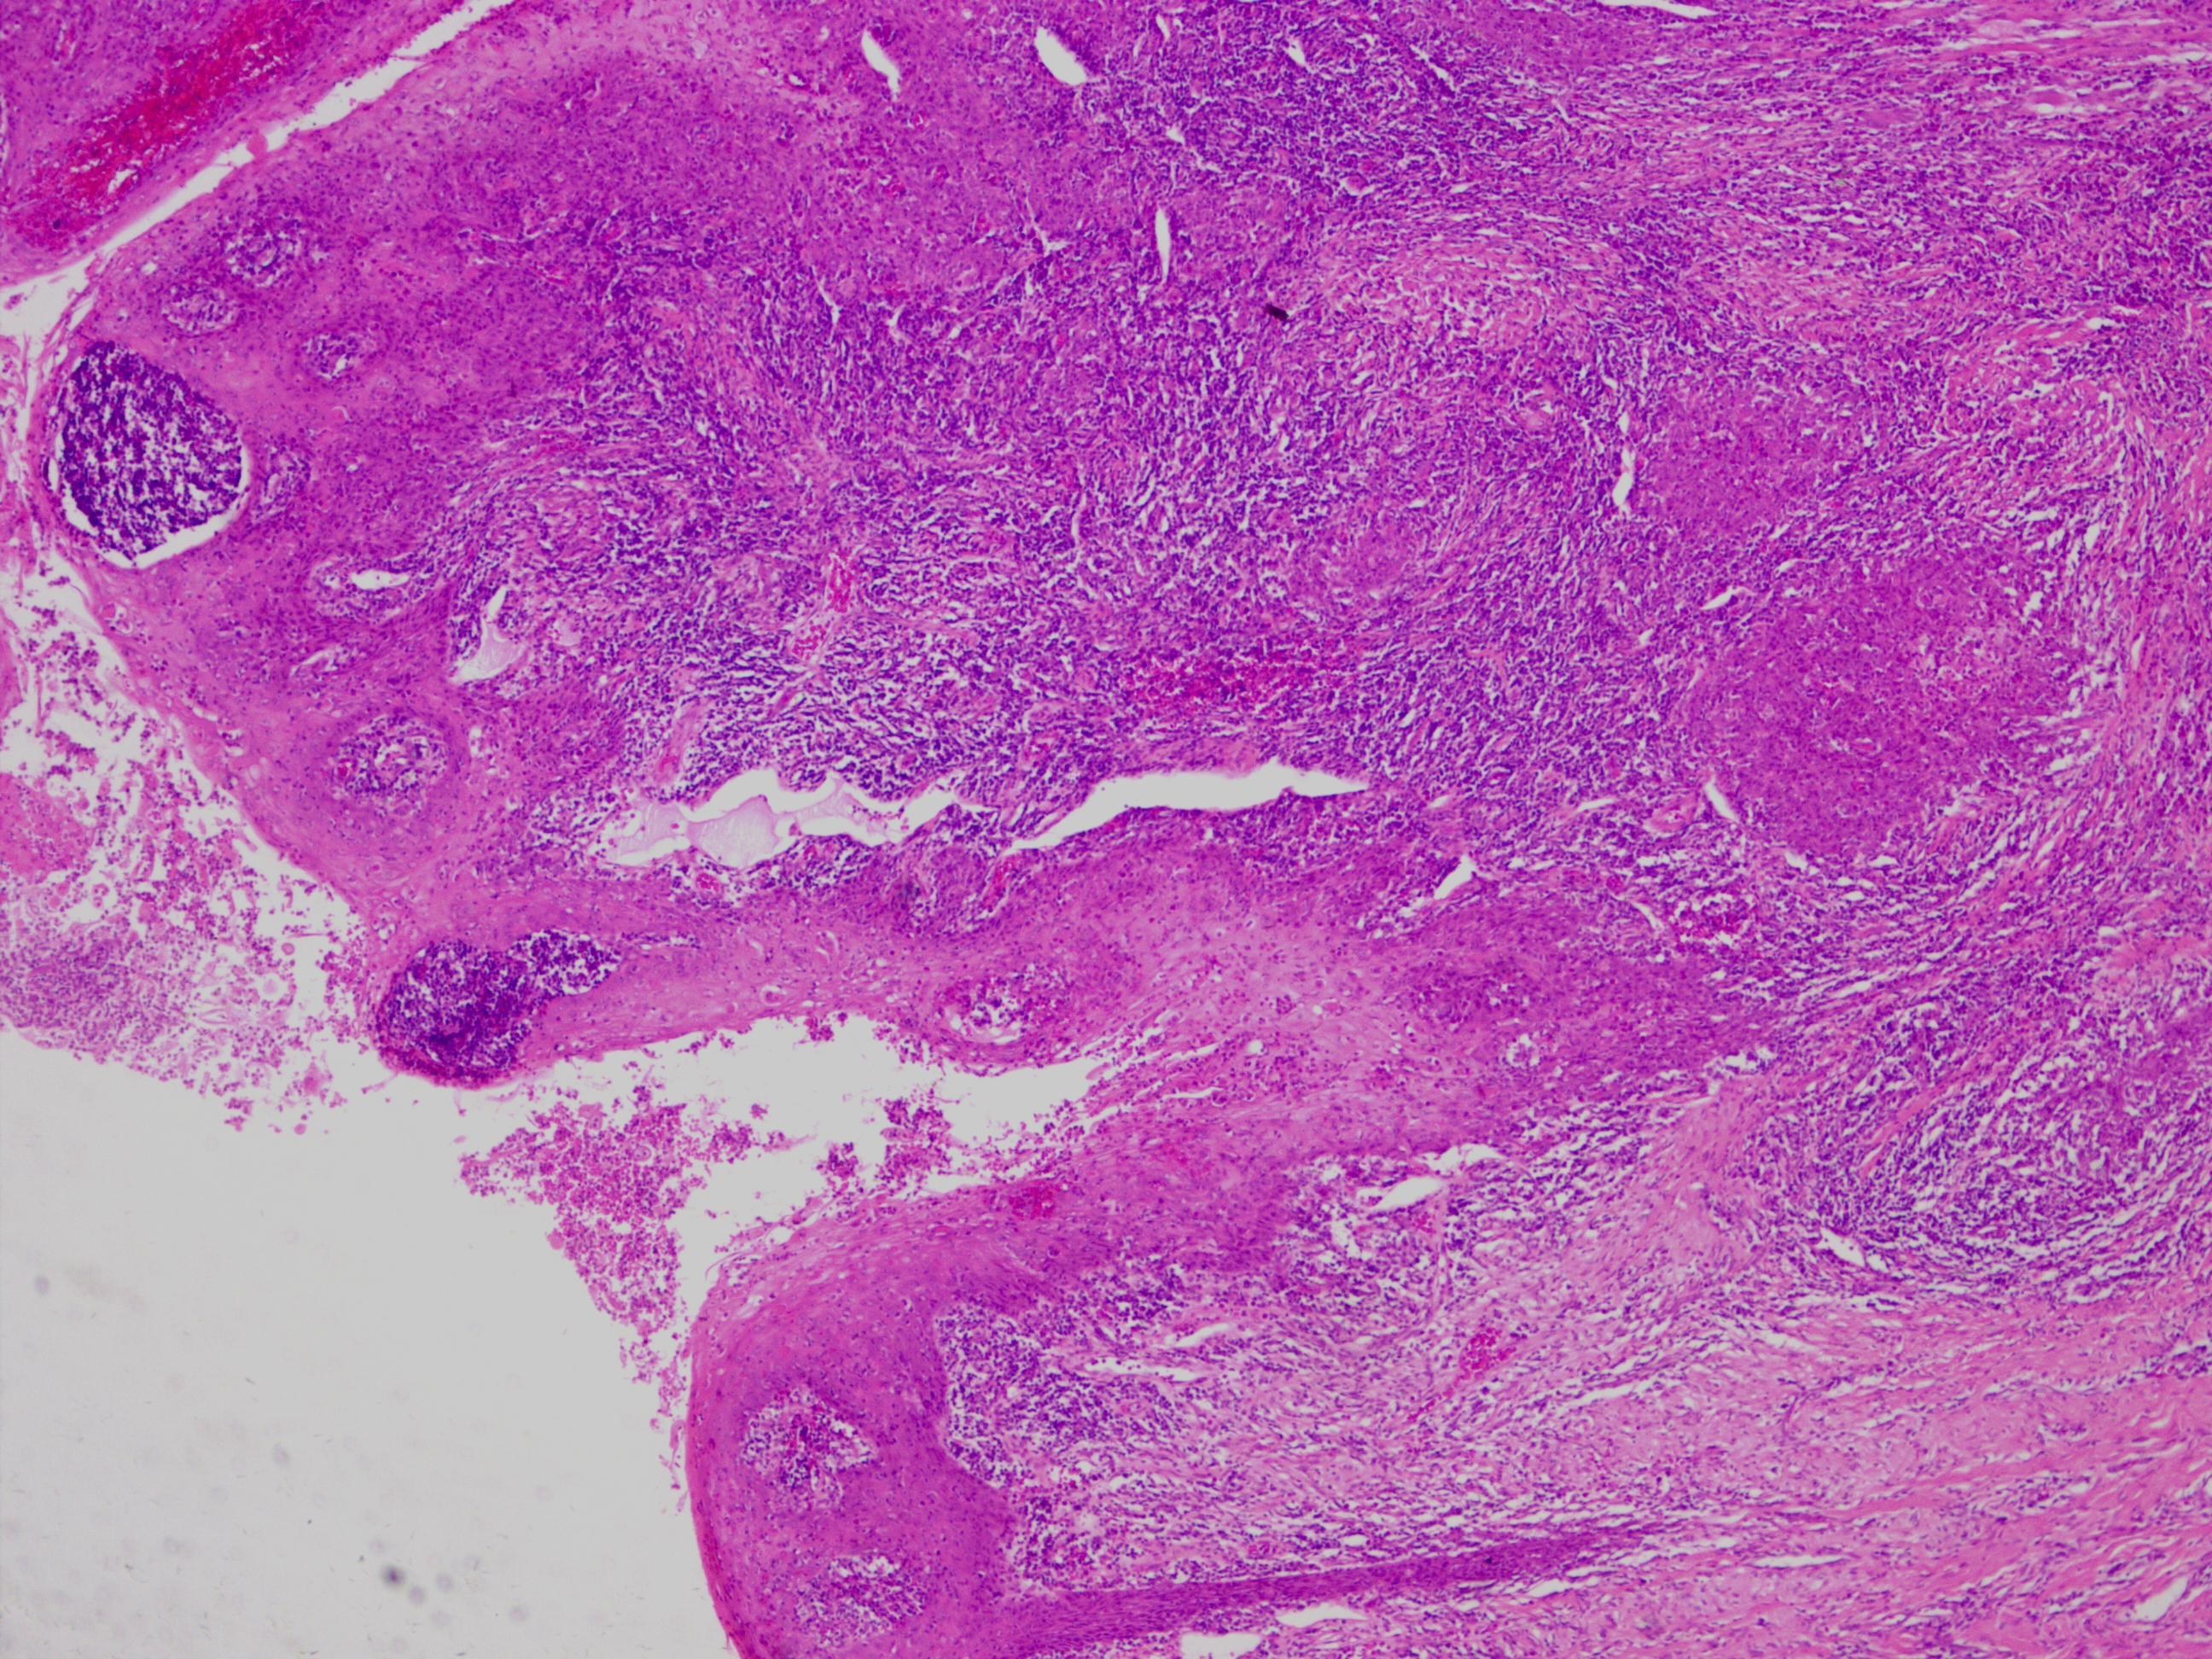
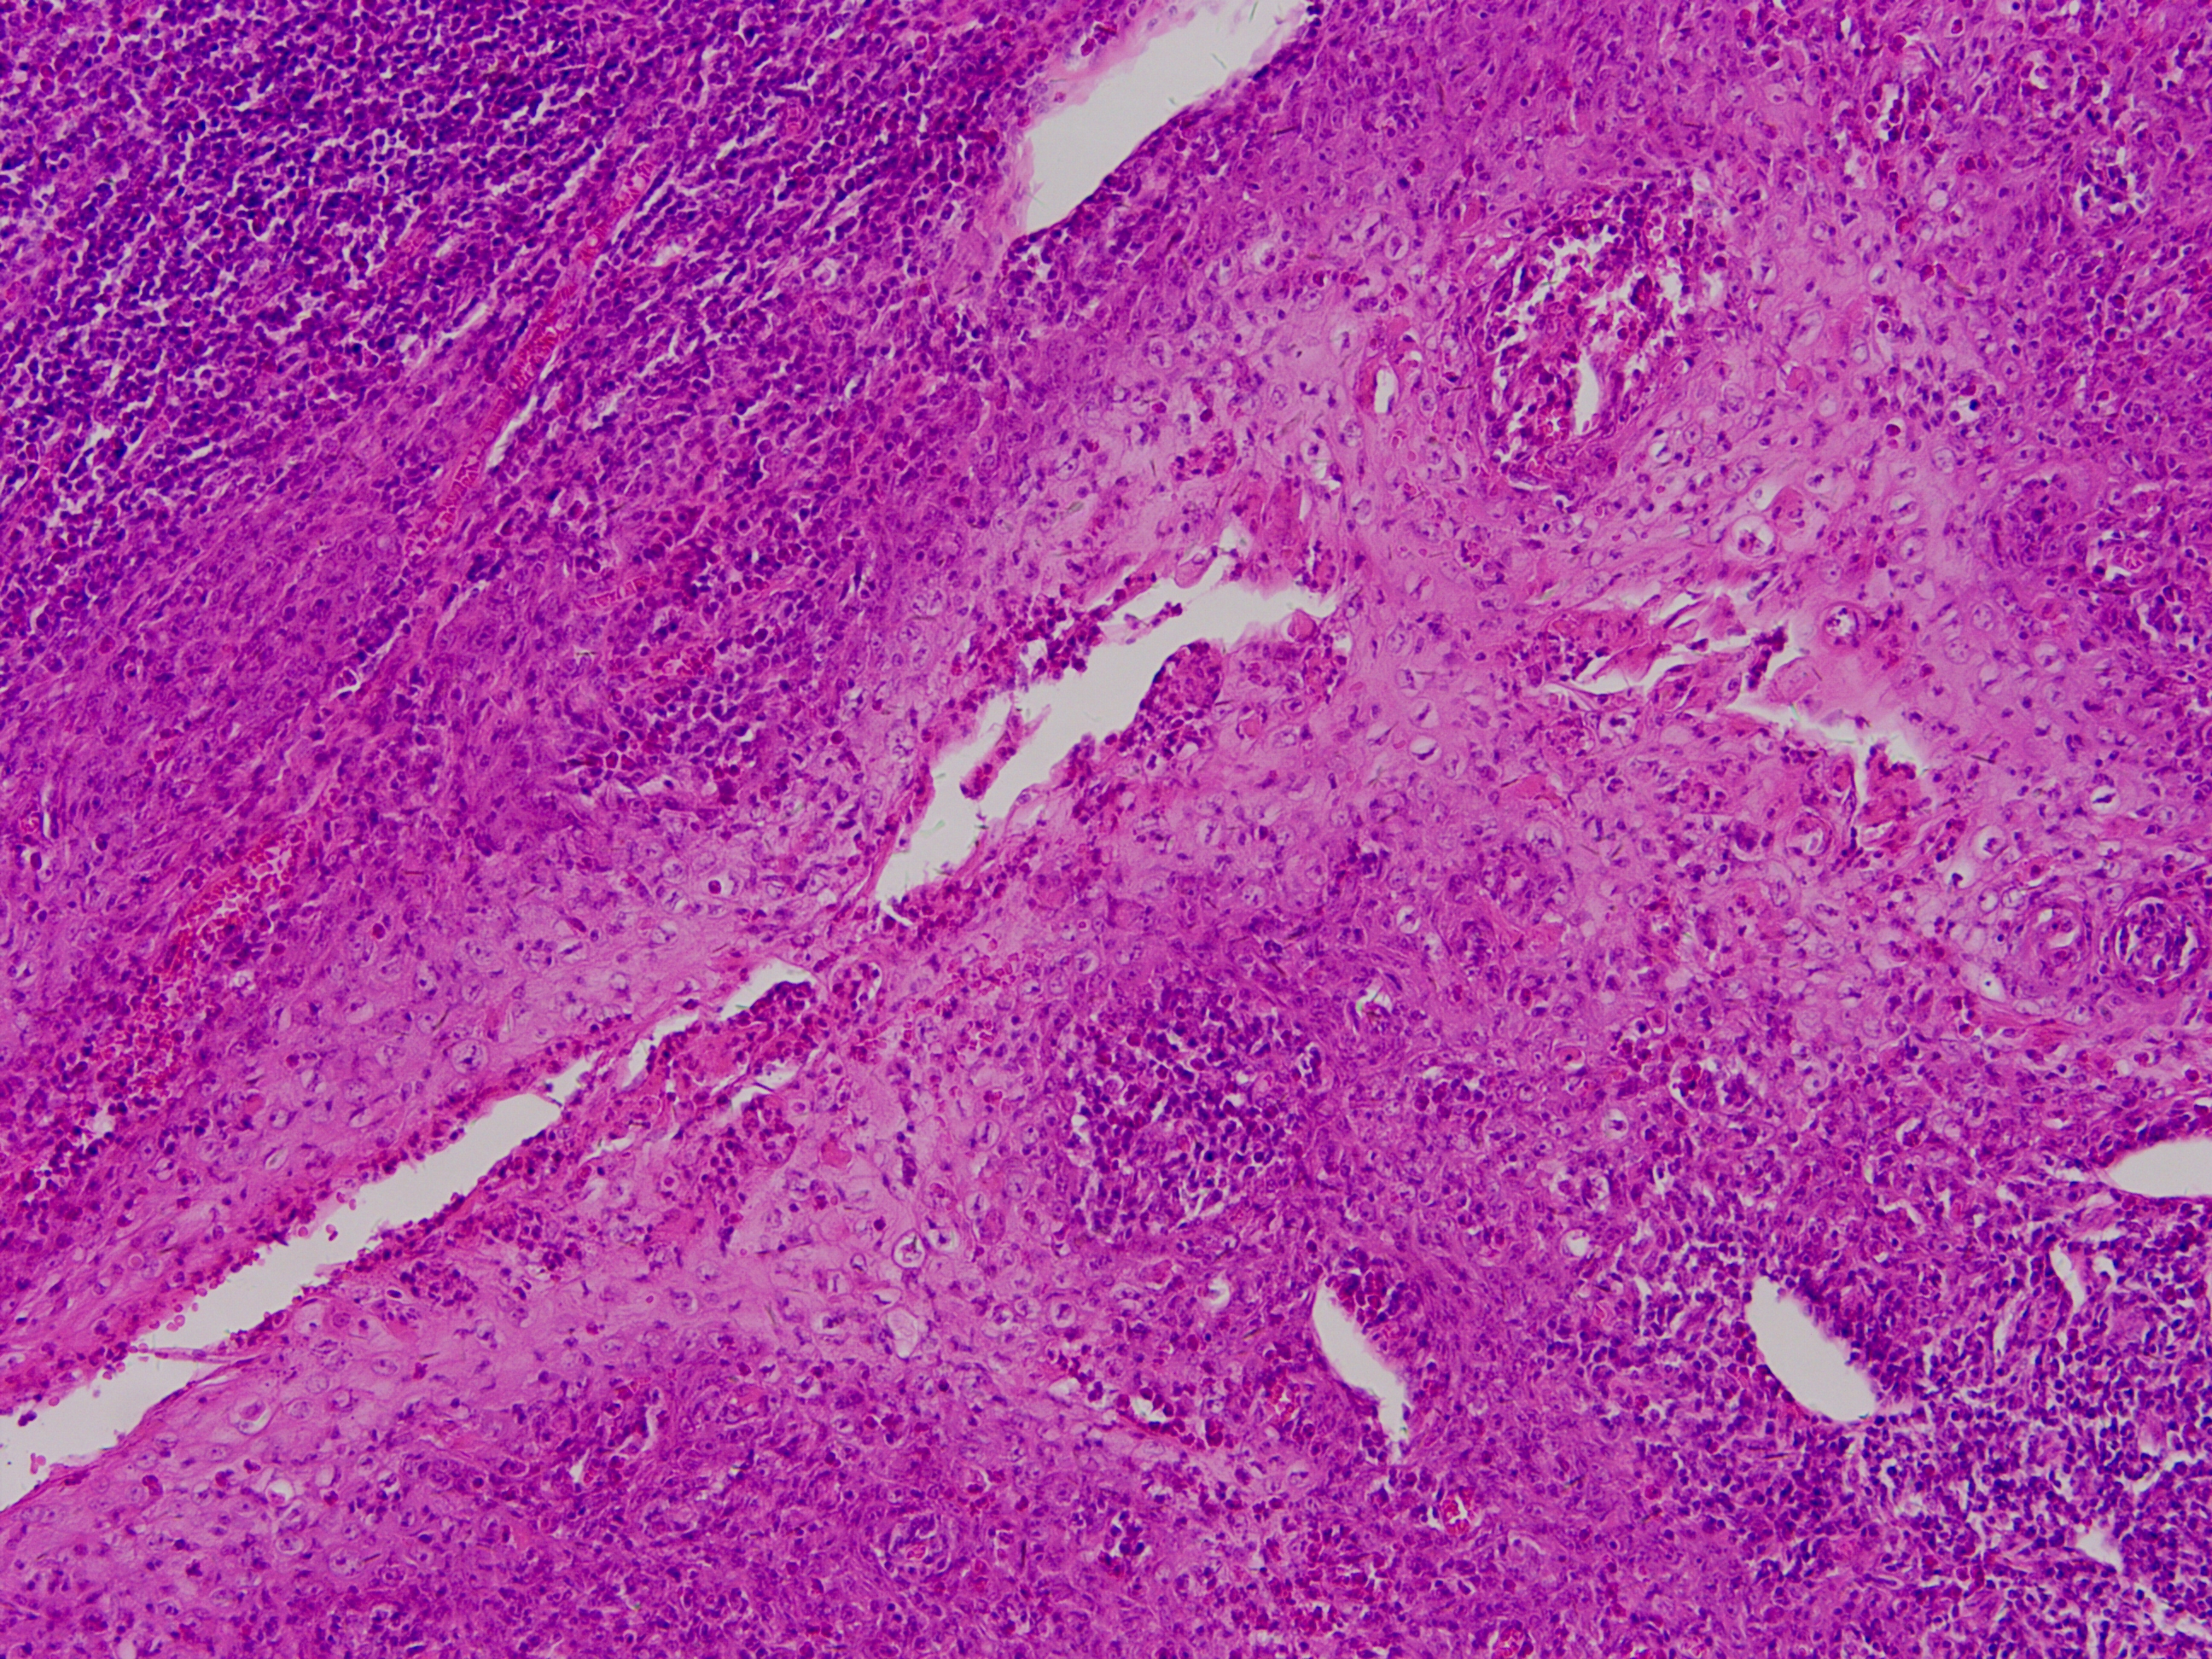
Figure 2. H&E, 10× objective.
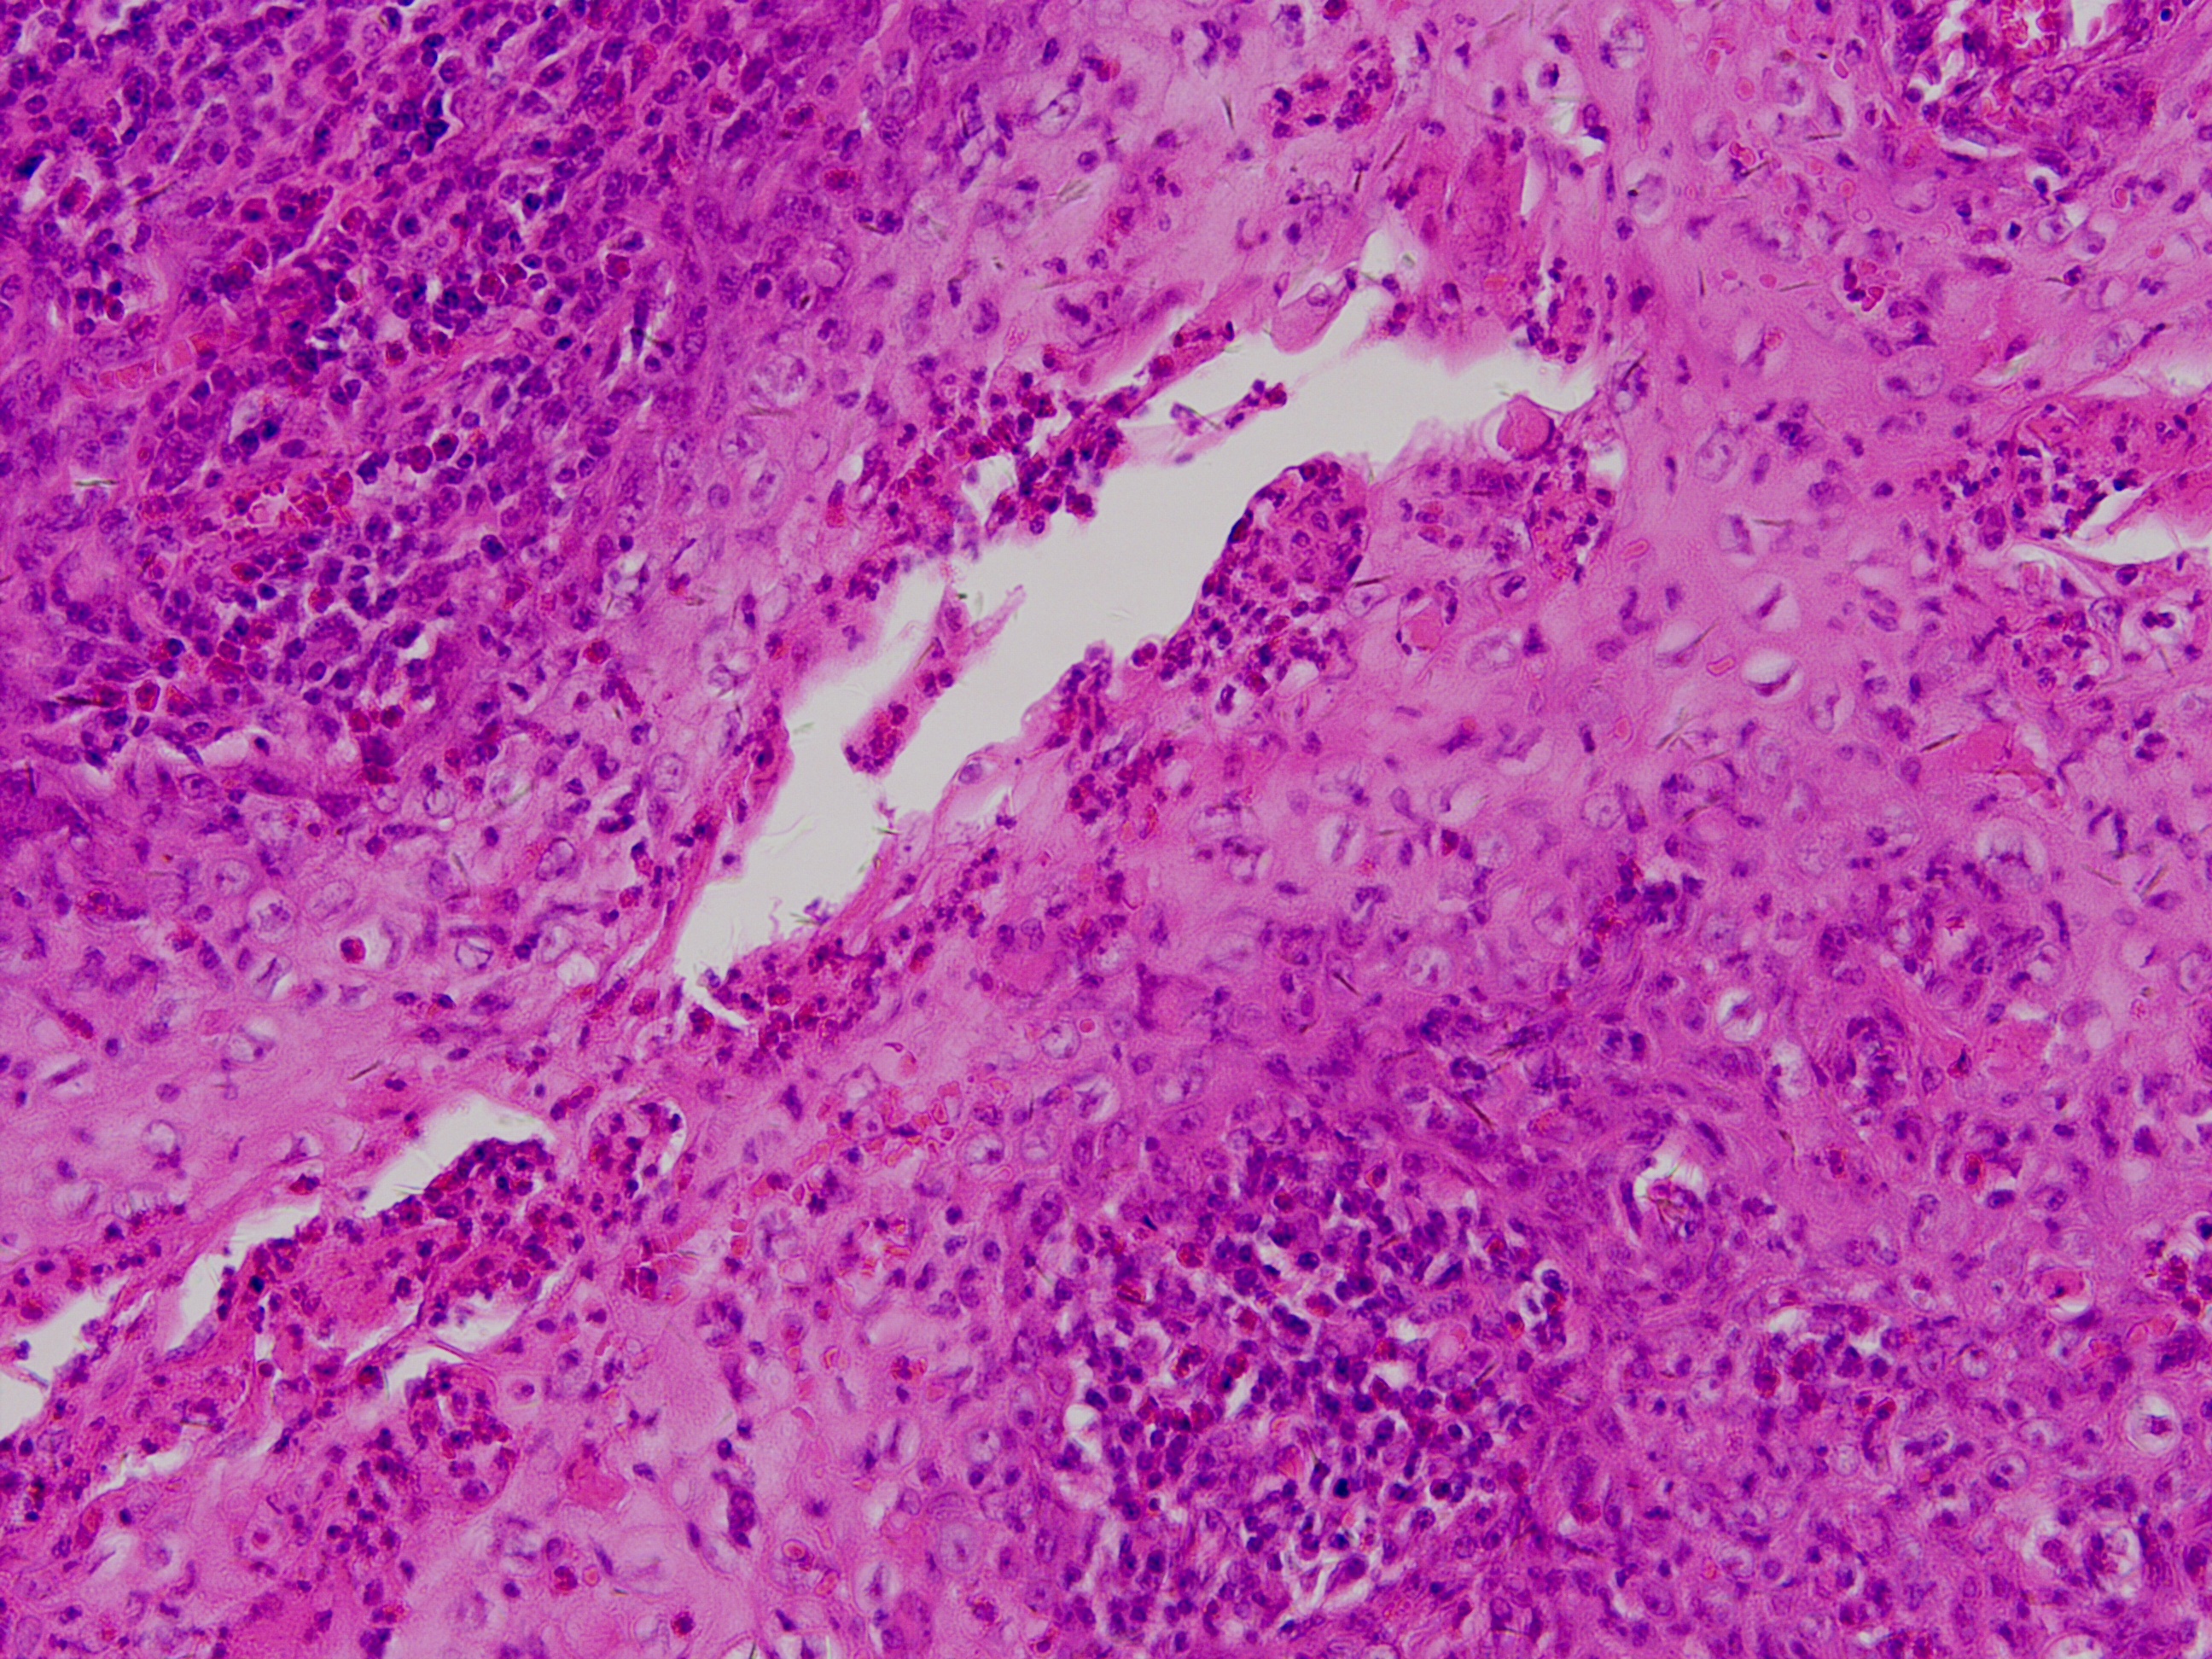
Figure 3. H&E, 20× objective.
Hematoxylin and eosin section from the buccal mucosa, with the tumor photographed through the microscope.
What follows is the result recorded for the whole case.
The patient's tumor was reported as oral squamous cell carcinoma, poorly differentiated.